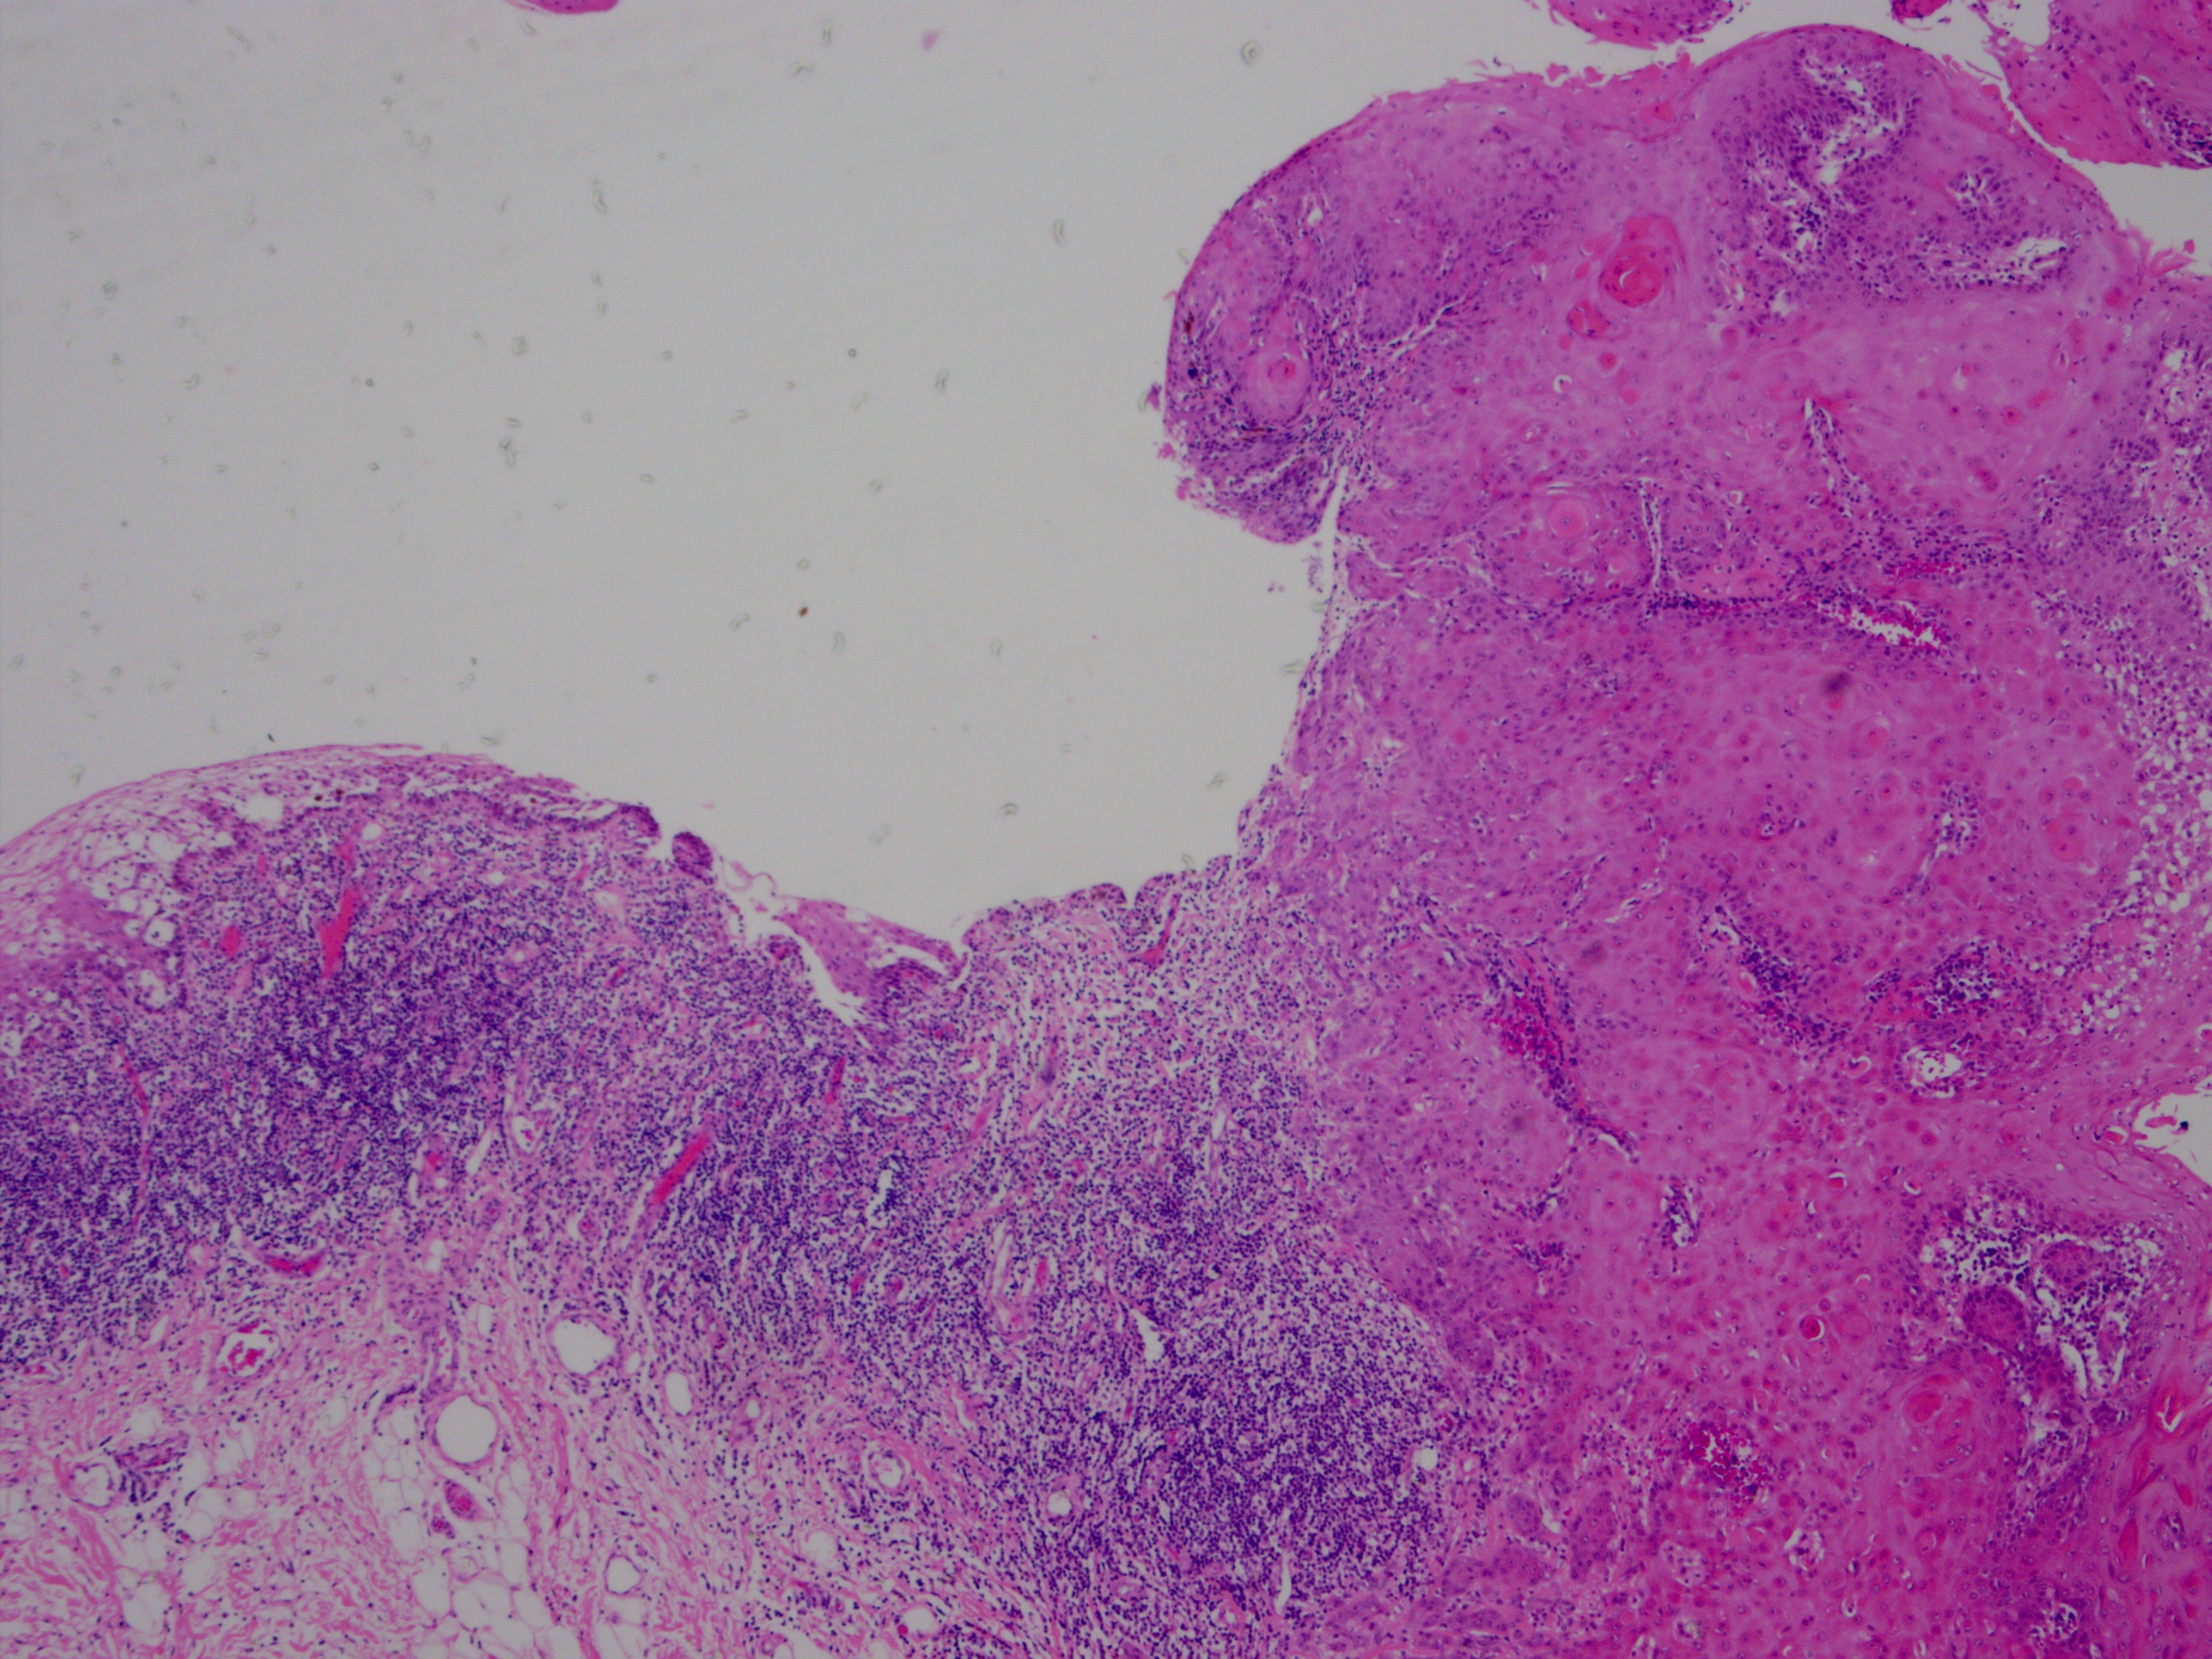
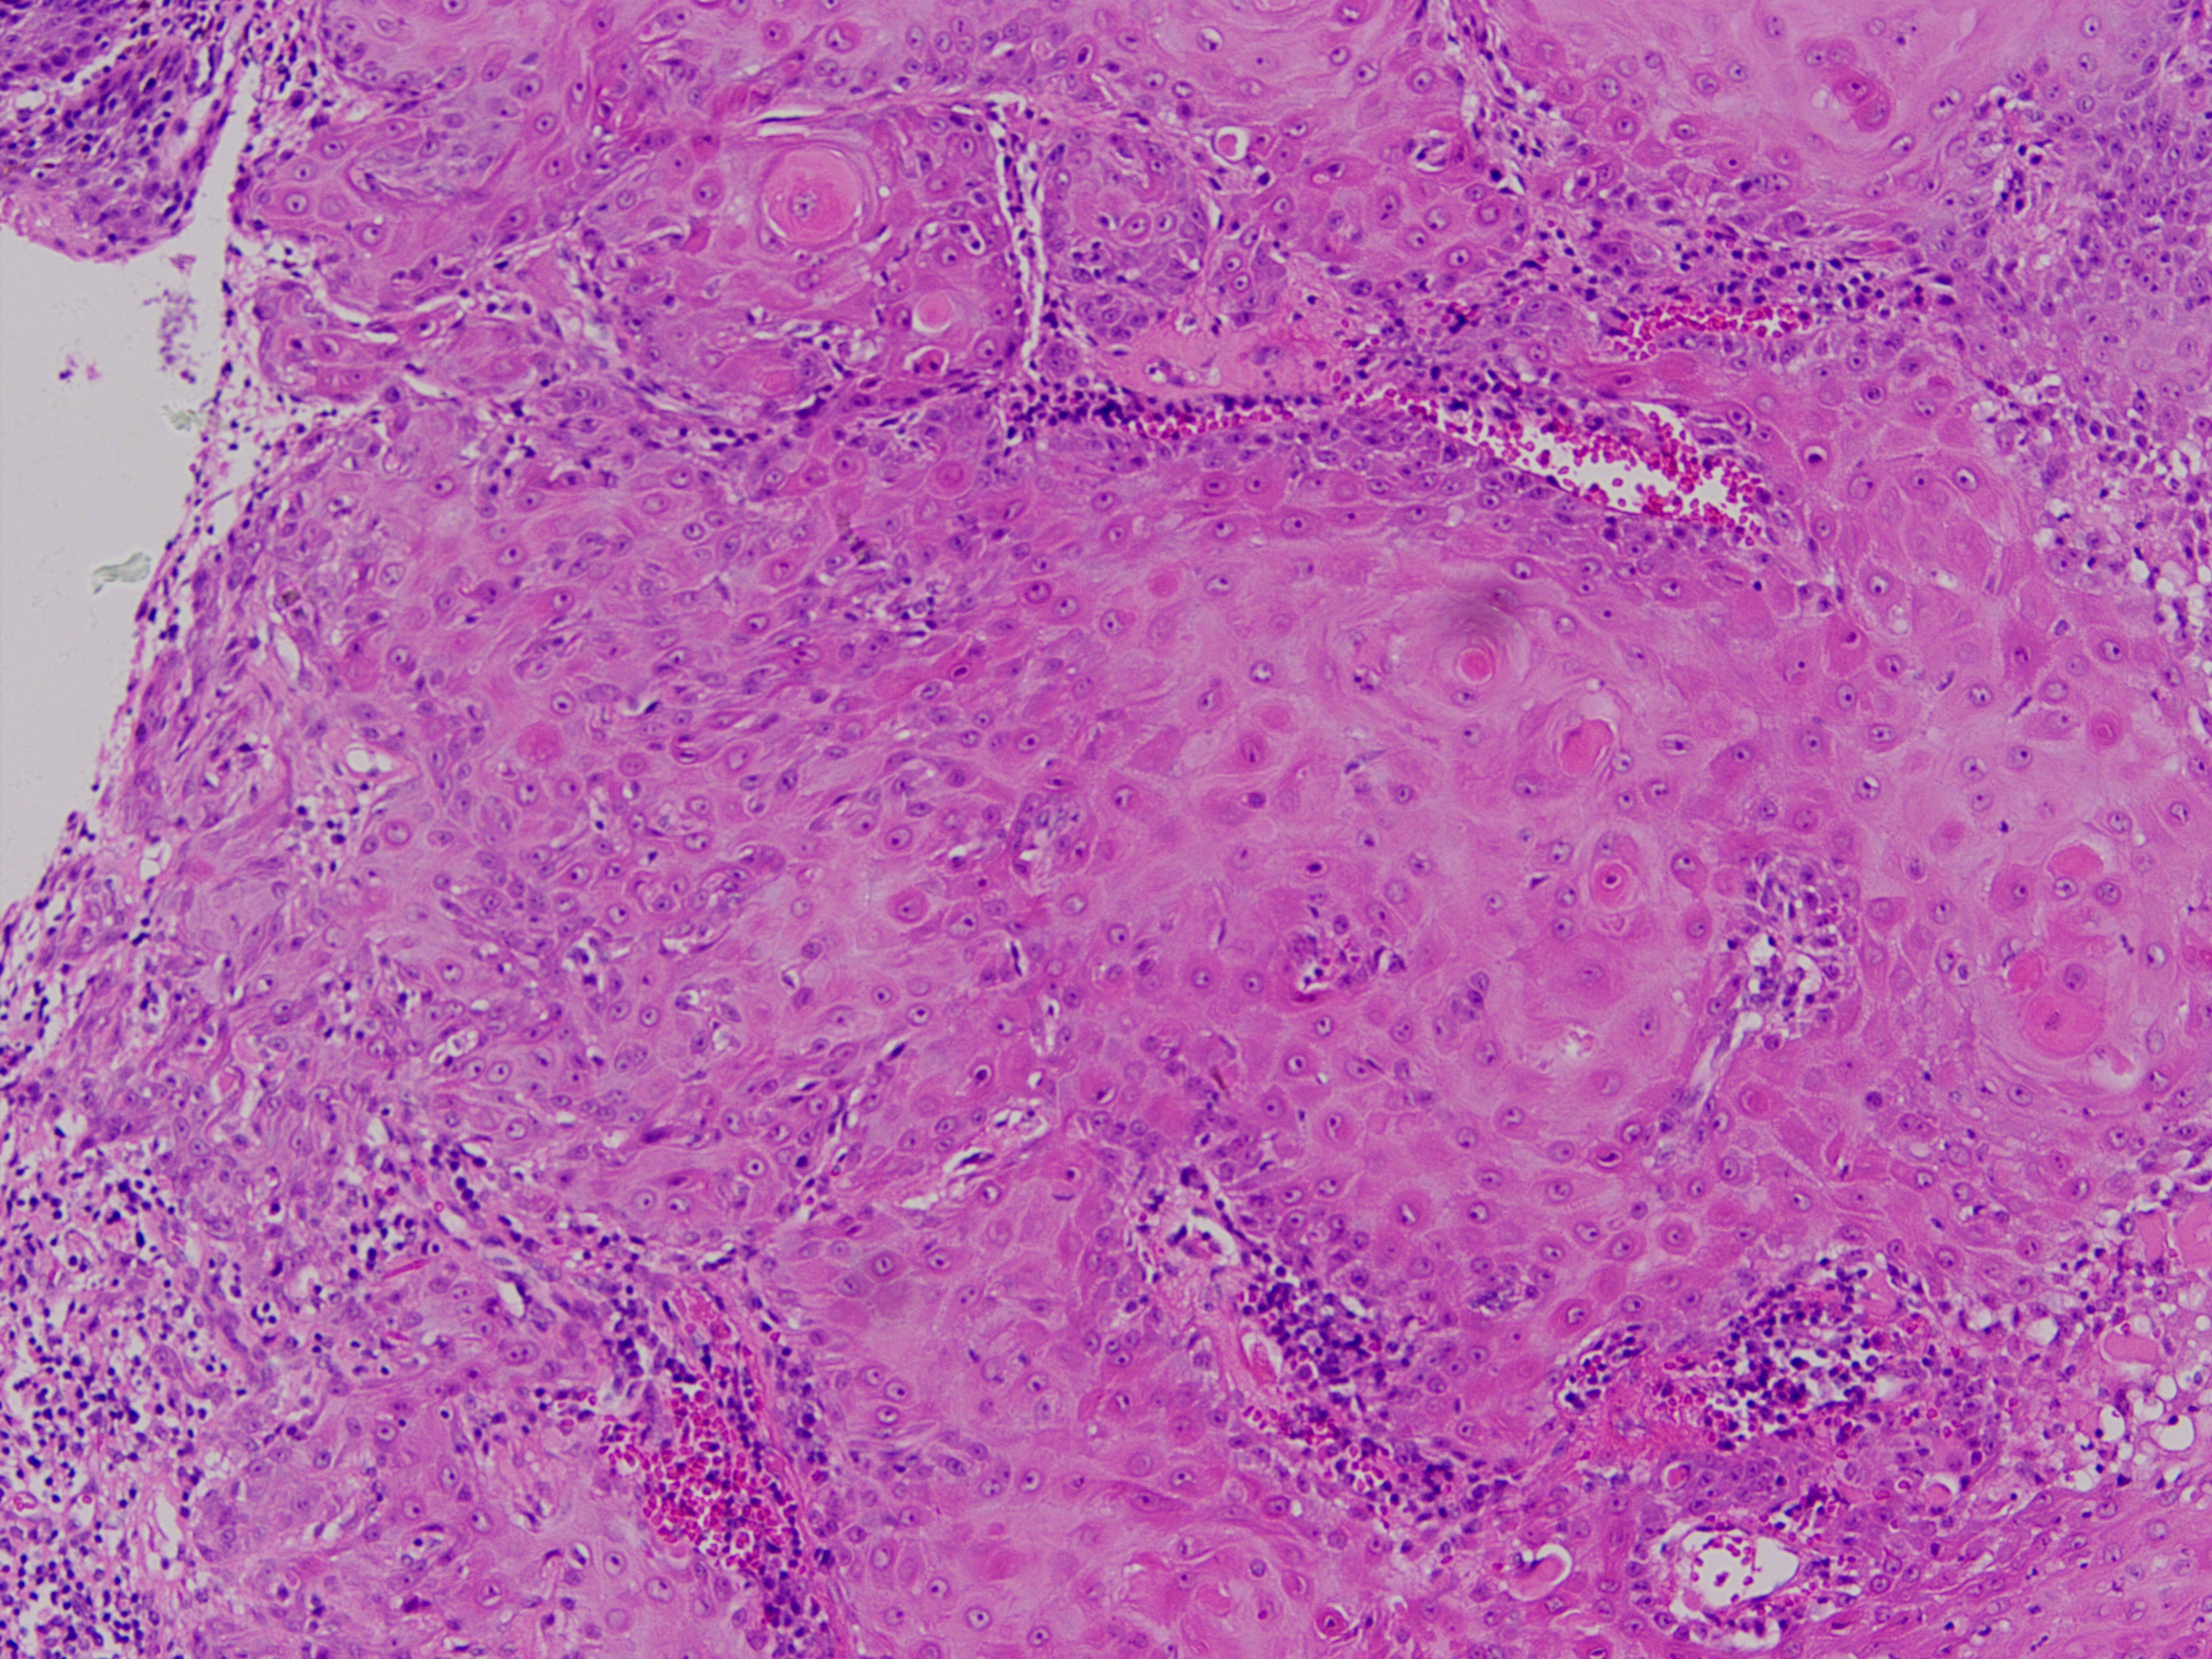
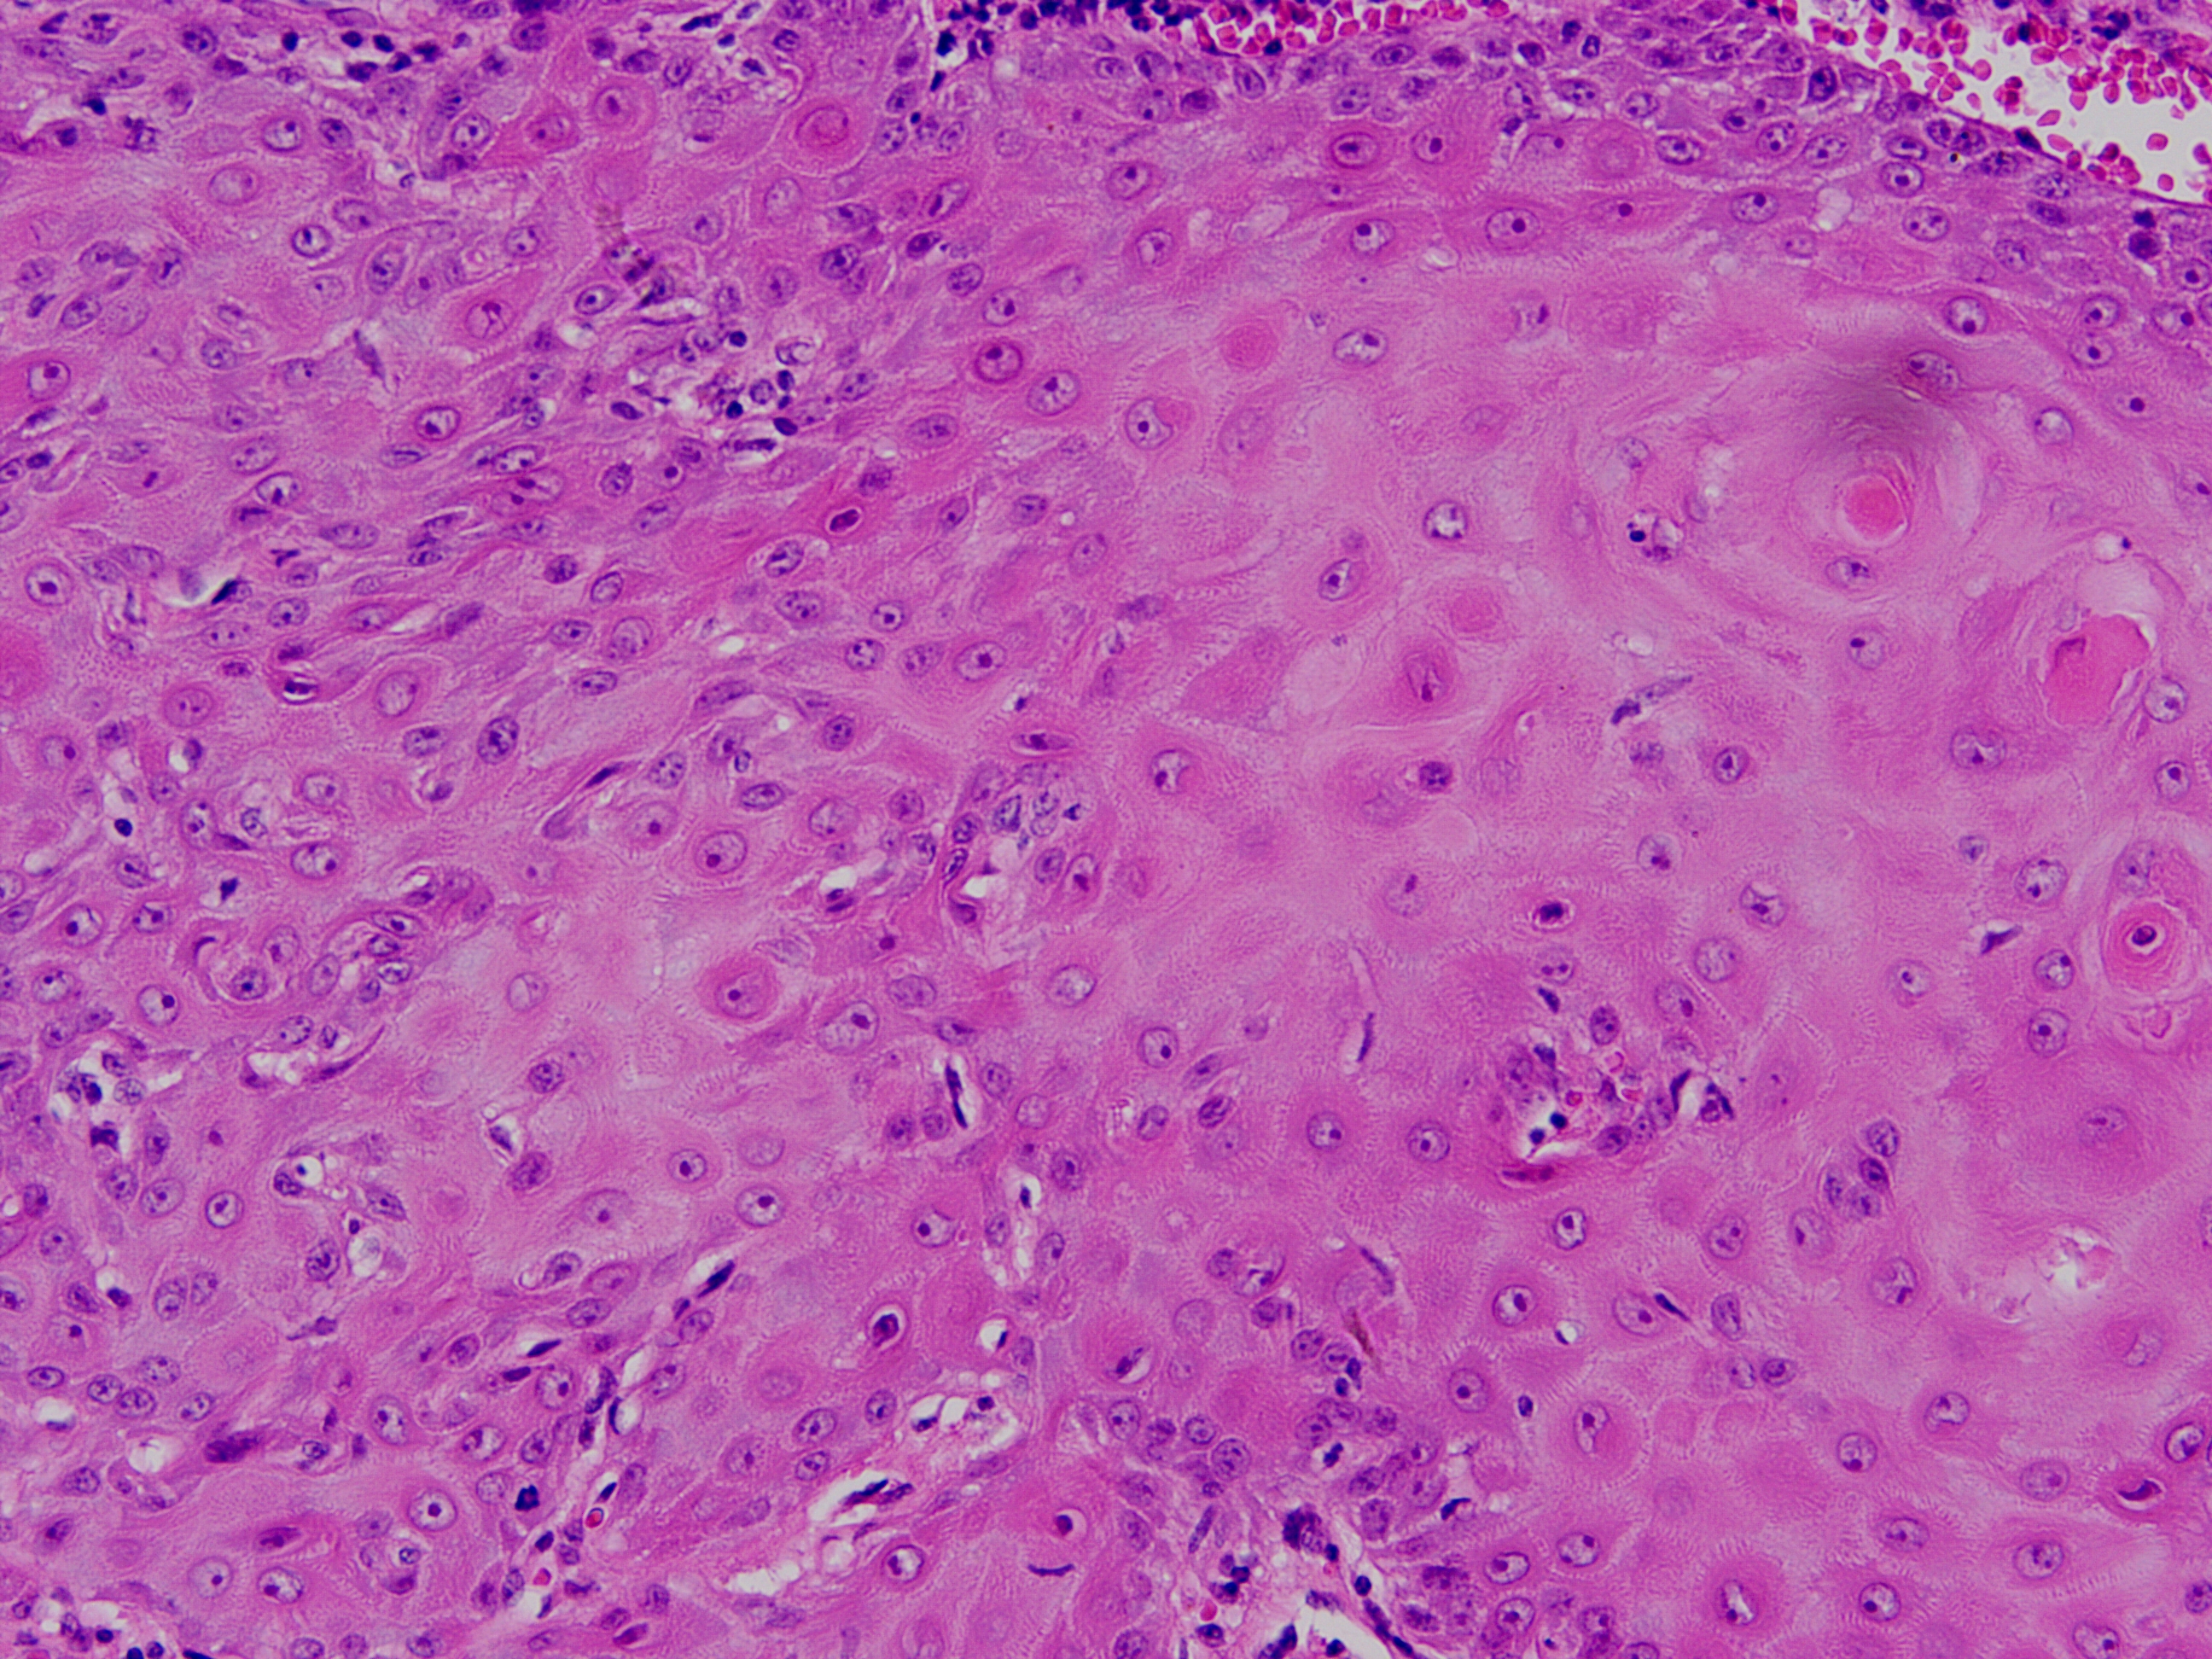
H&E section from the gingiva or jaw showing the lesion using 4x, 10x and 20x objectives, in that order.
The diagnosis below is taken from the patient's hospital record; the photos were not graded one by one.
{"diagnosis": "oral squamous cell carcinoma", "differentiation": "well differentiated"}